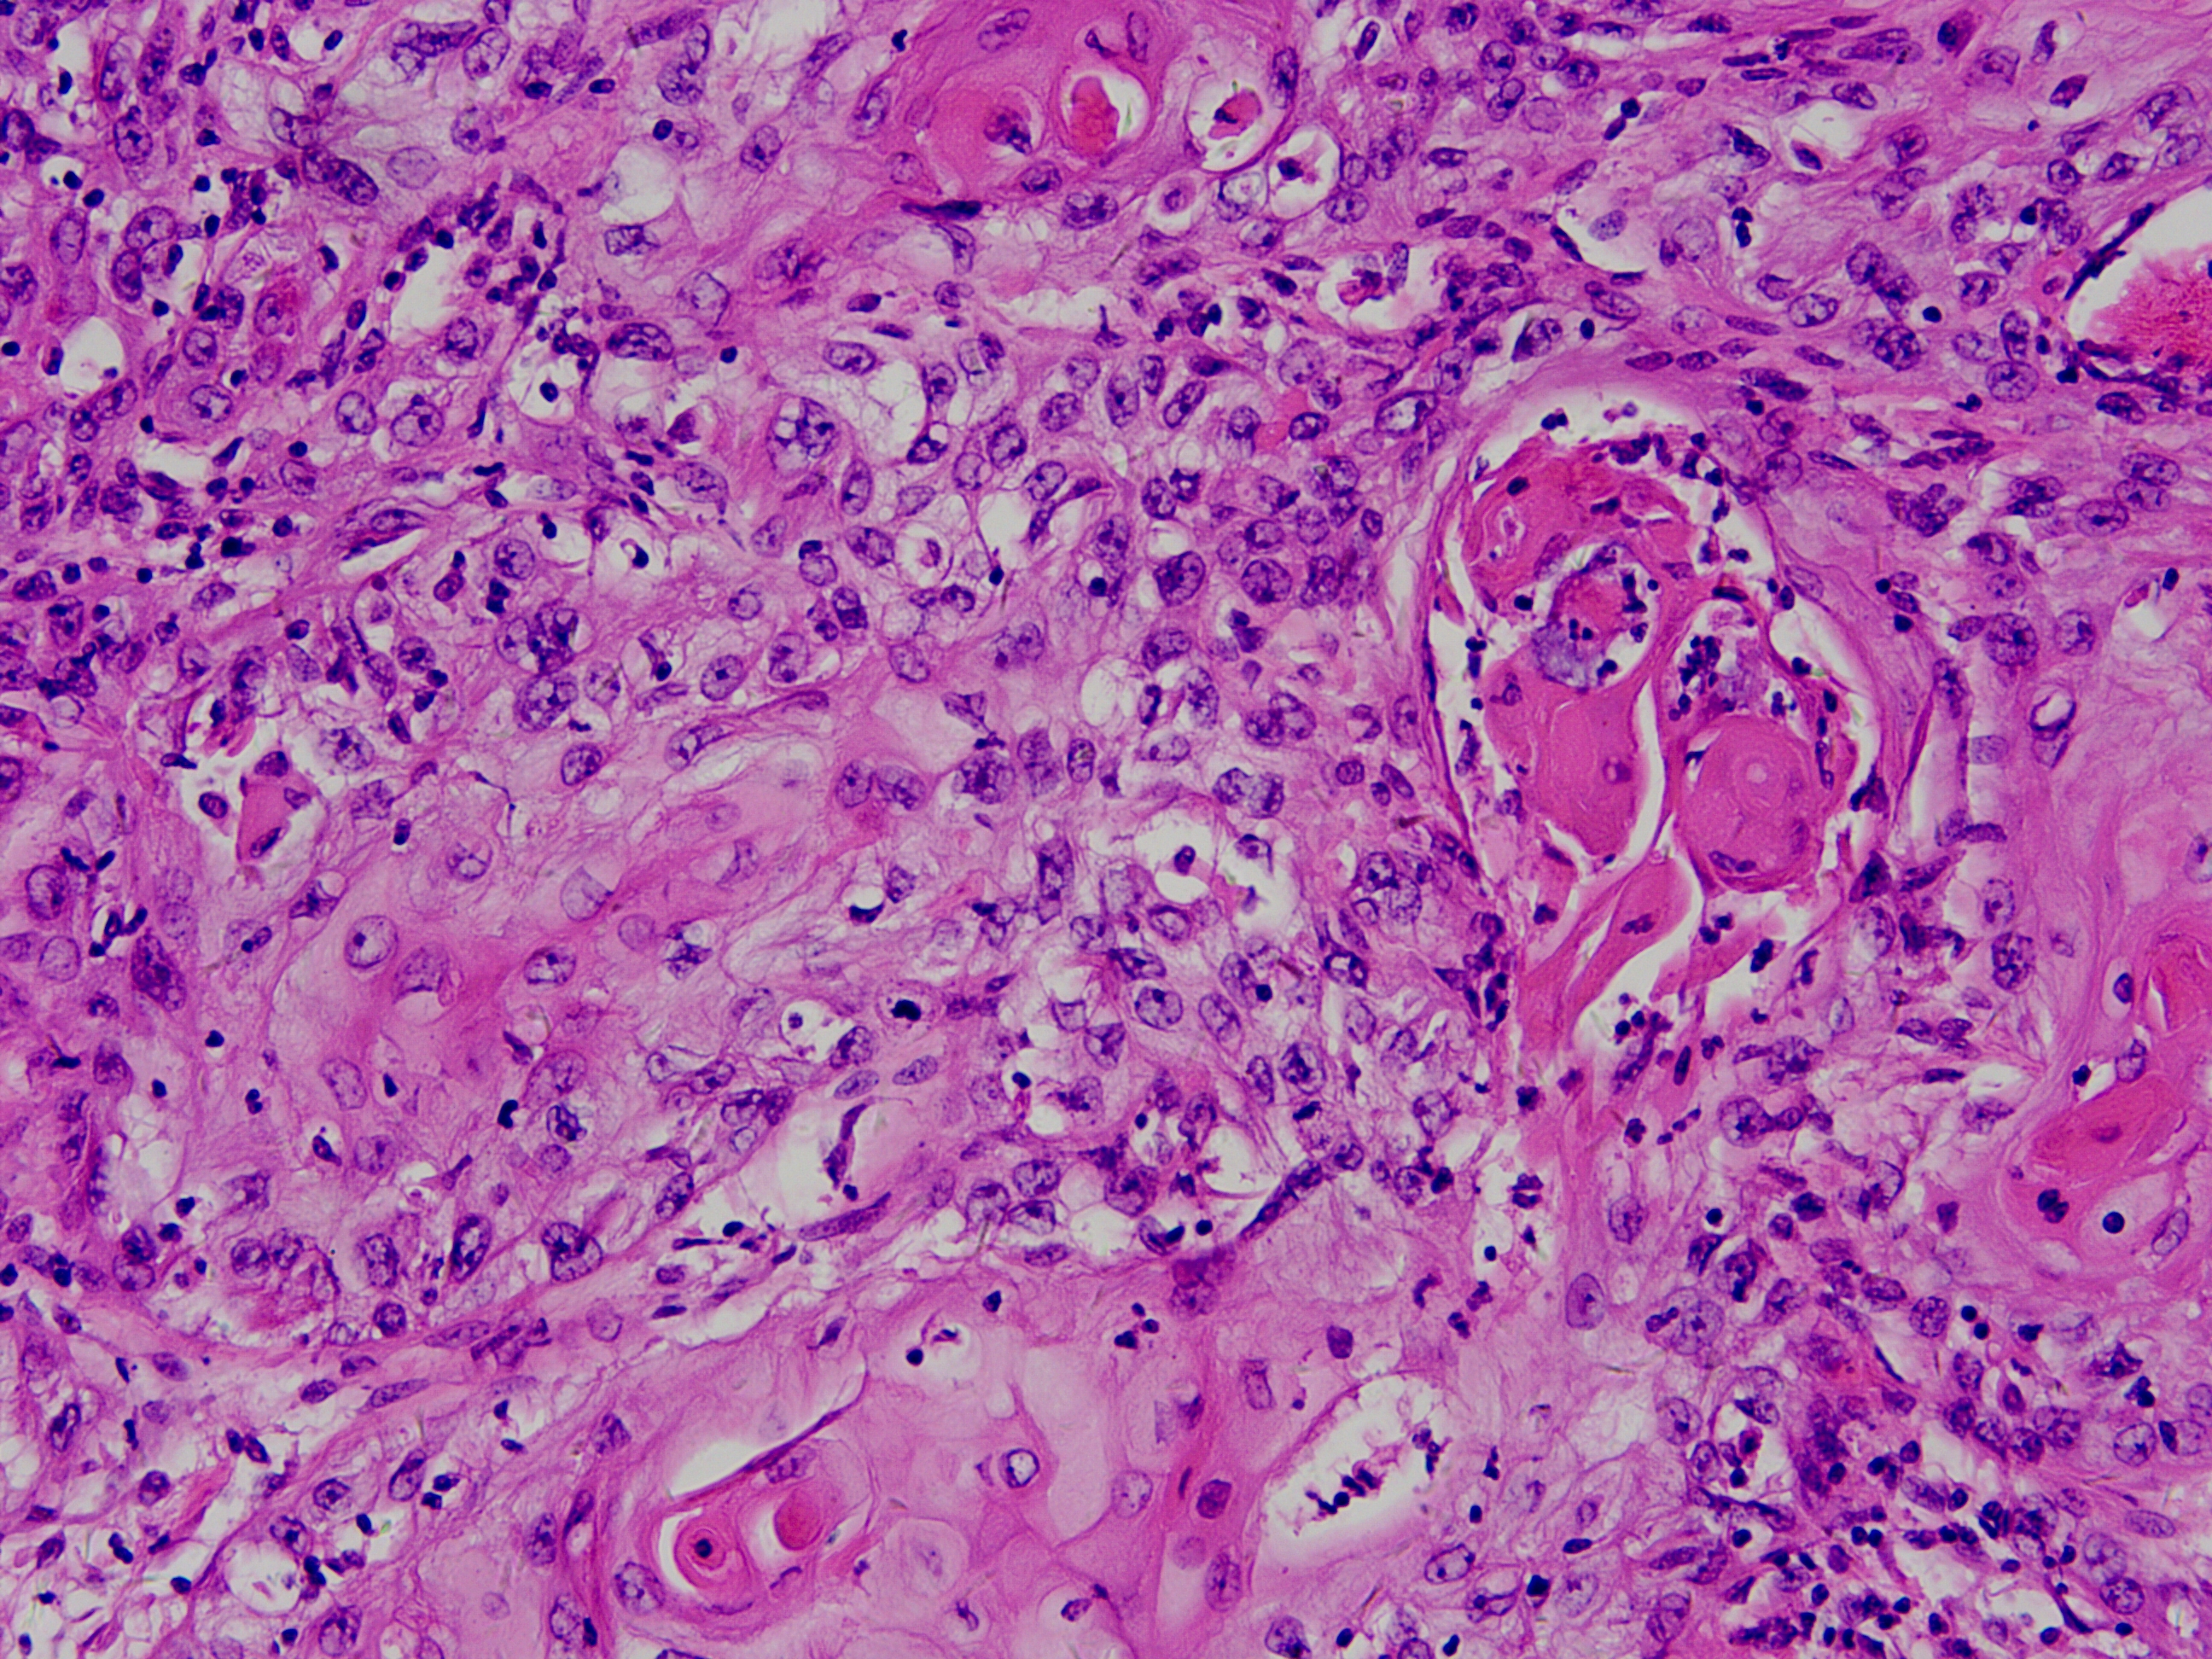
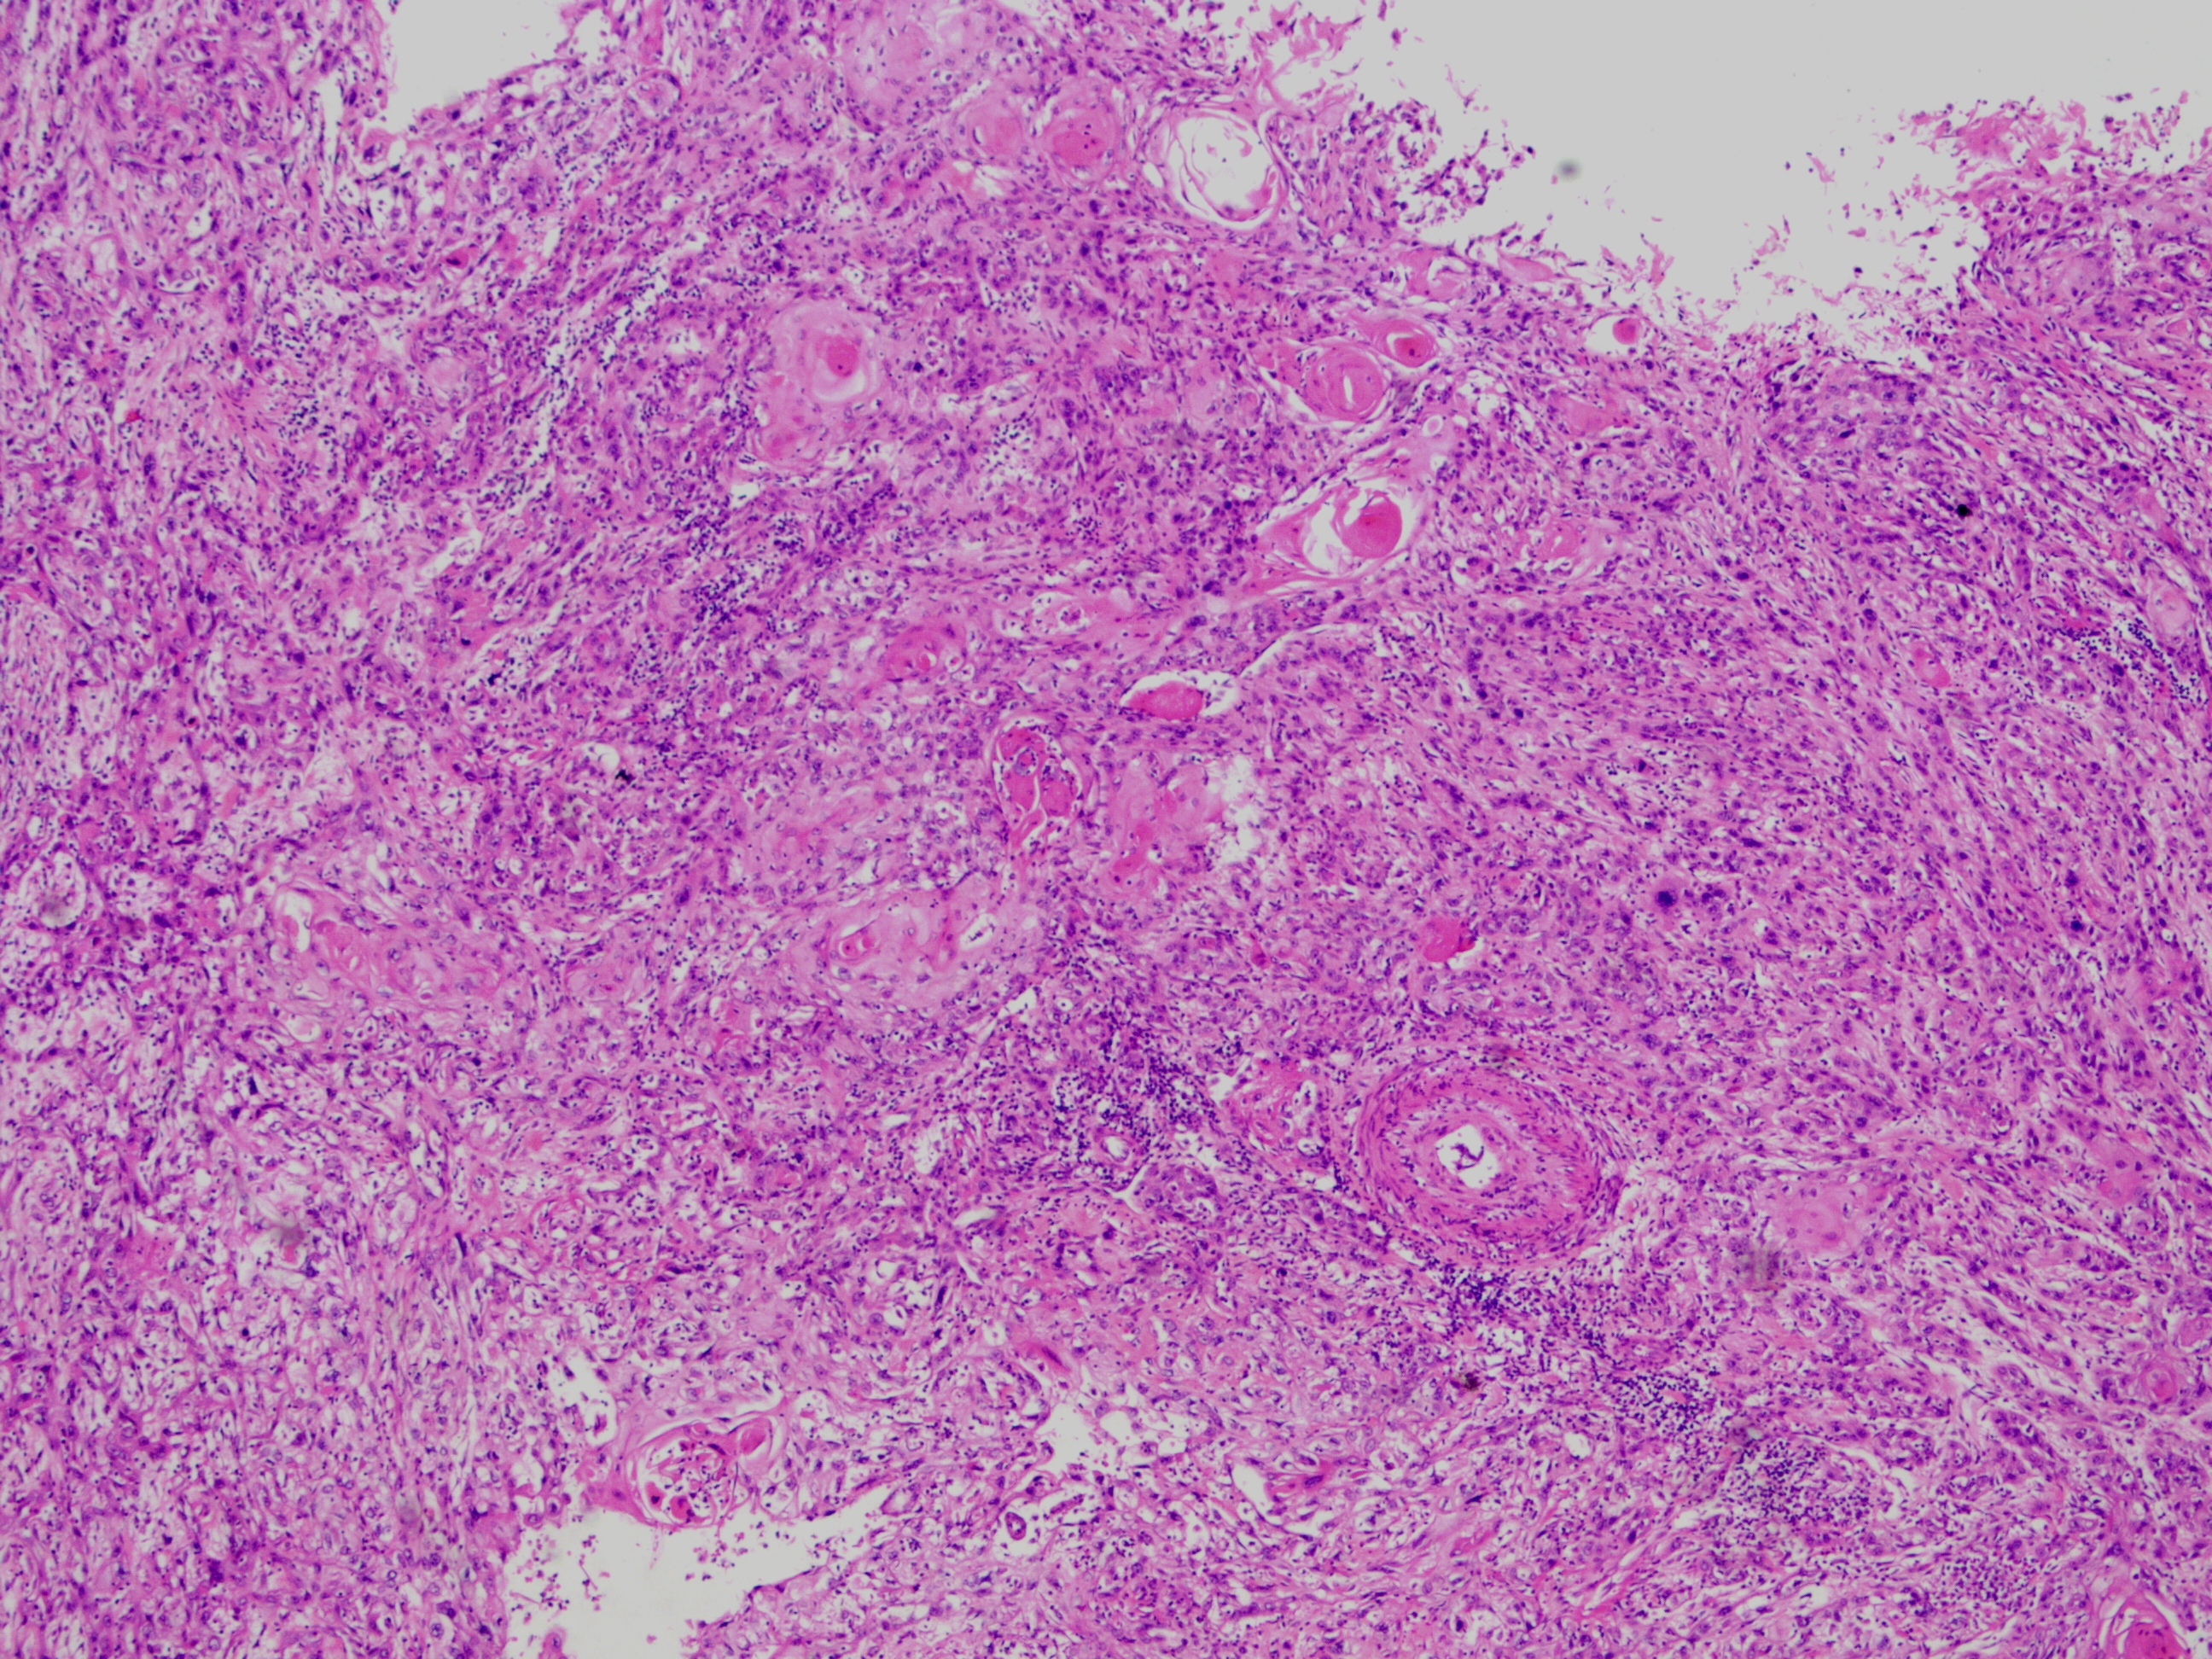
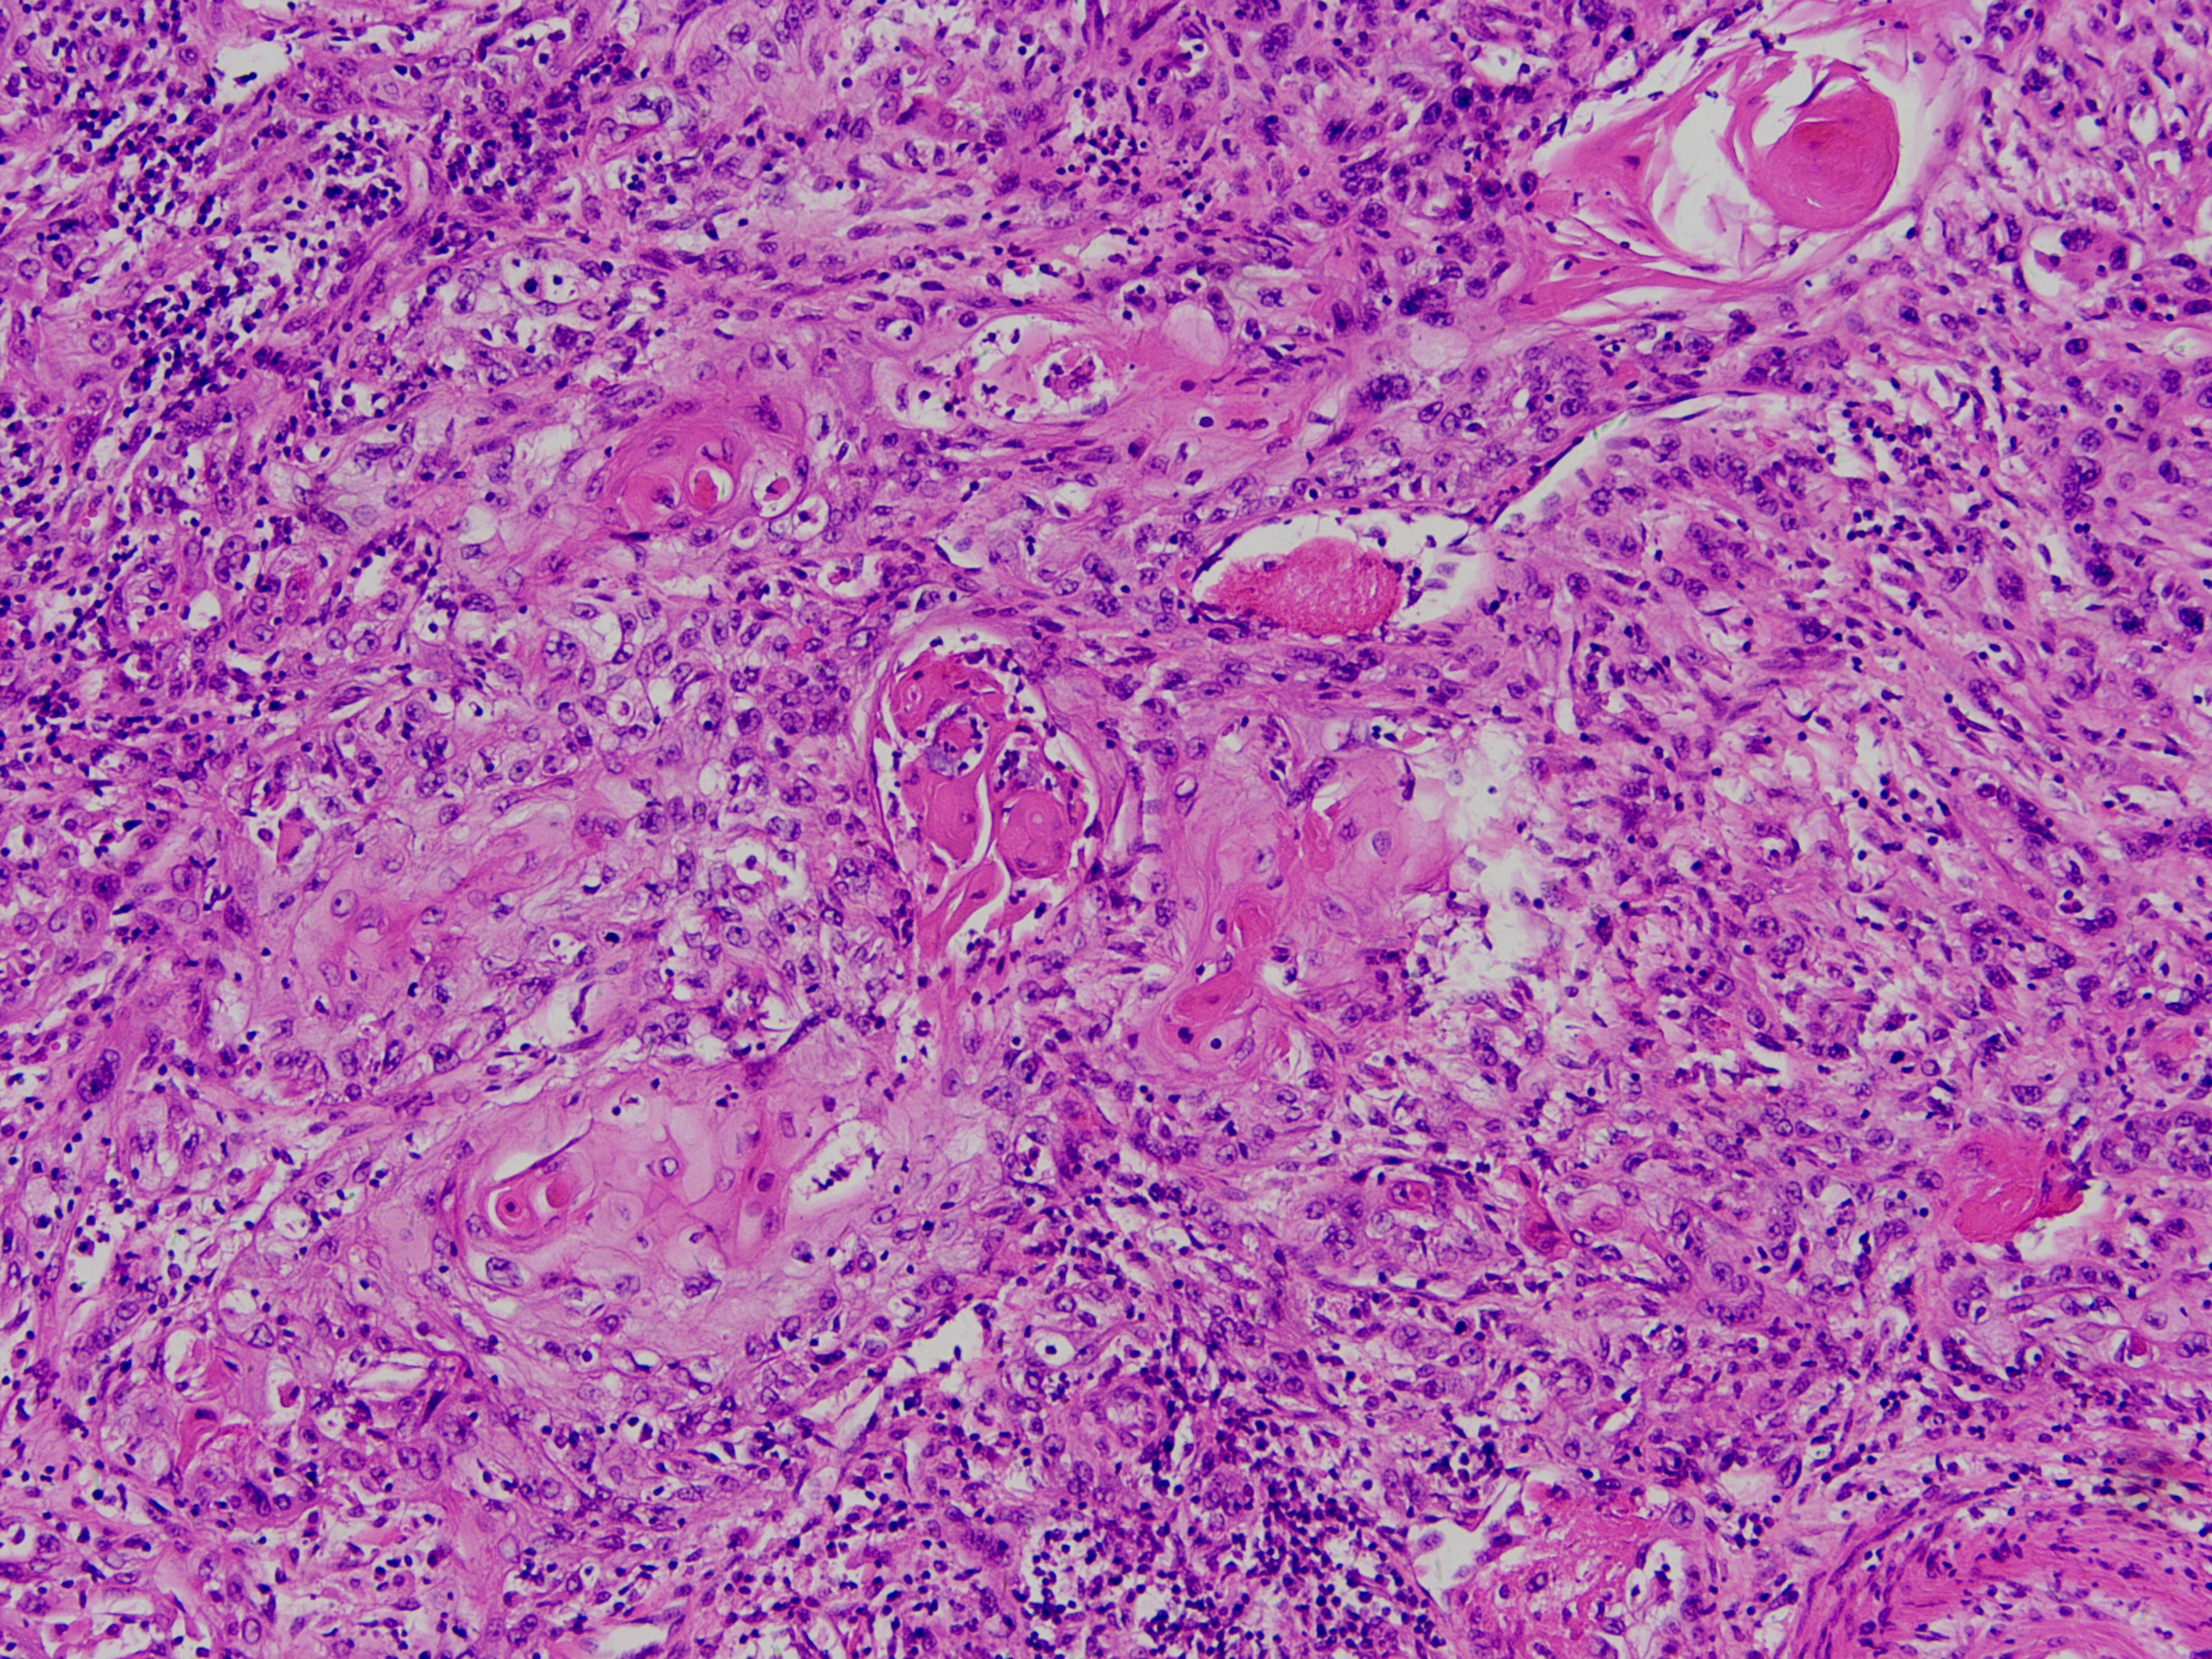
H&E-stained tissue from a patient who had surgery for a lesion of the mouth or throat. The photos show the central part of the tumor using 20x, 4x and 10x objectives, in that order.
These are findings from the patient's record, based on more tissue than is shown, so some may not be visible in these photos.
The recorded diagnosis is poorly differentiated squamous cell carcinoma. There is no record of perineural invasion (PNI) or vascular invasion. The resection margin was clear of tumor.